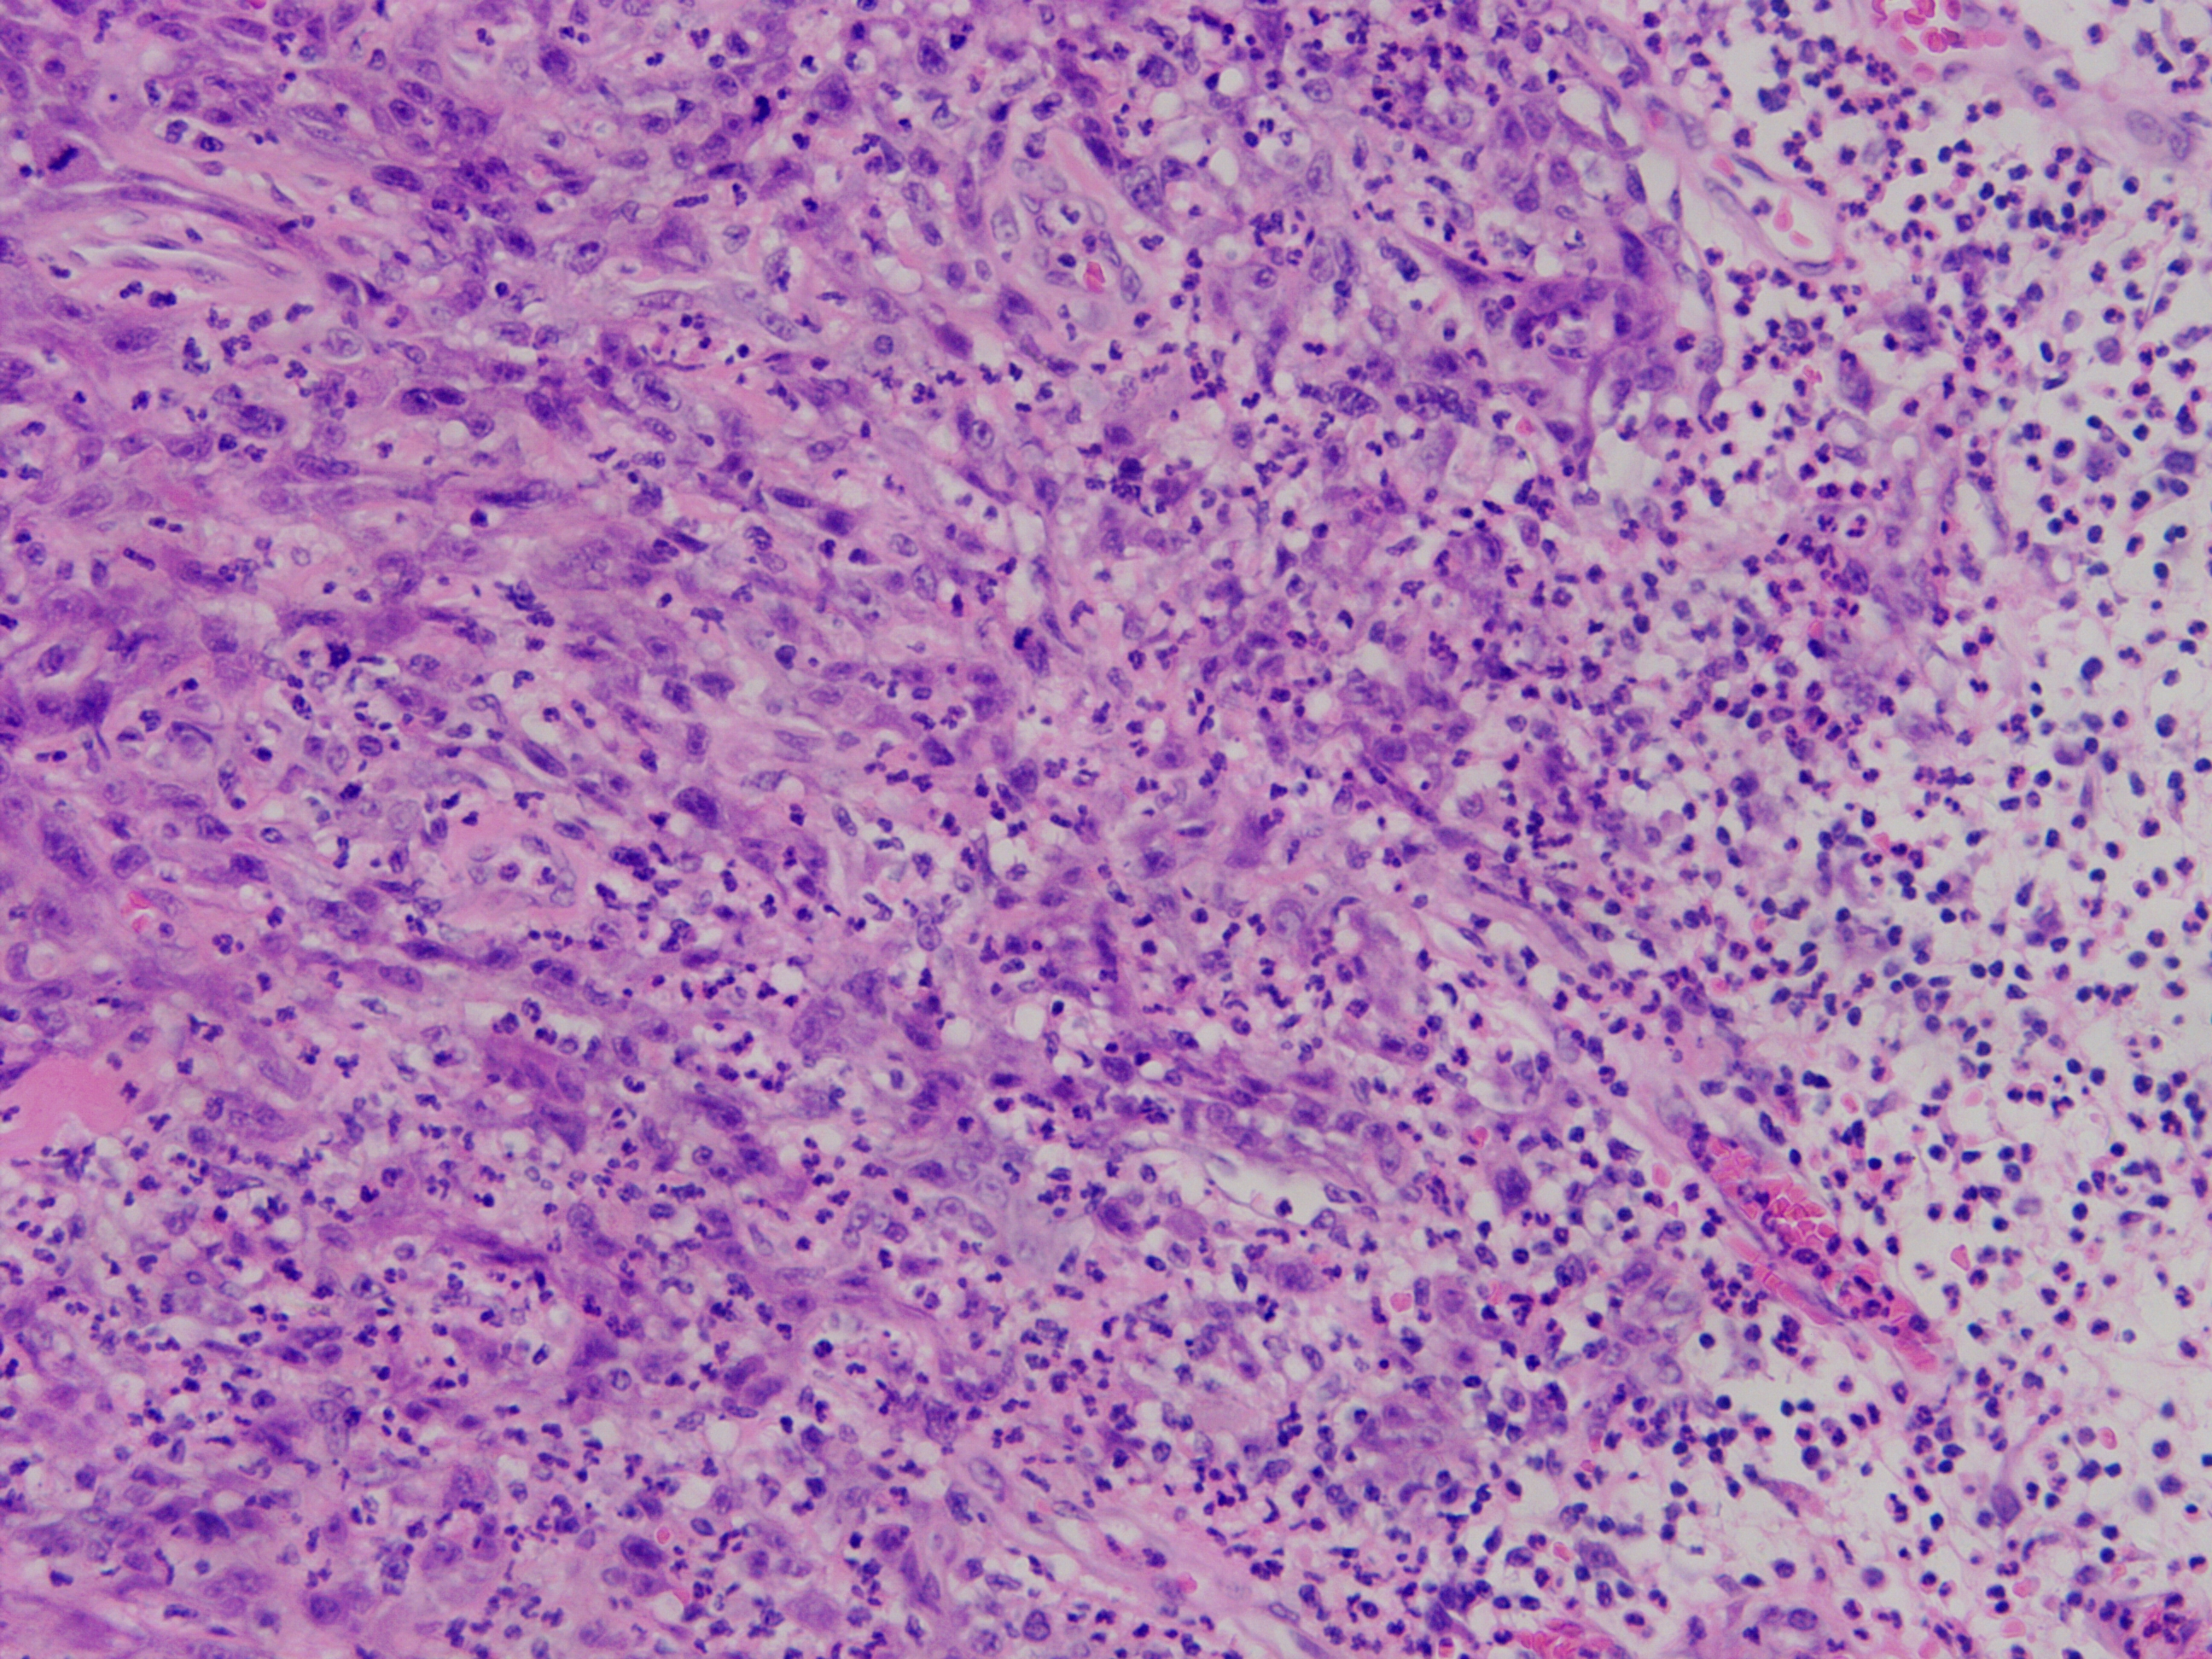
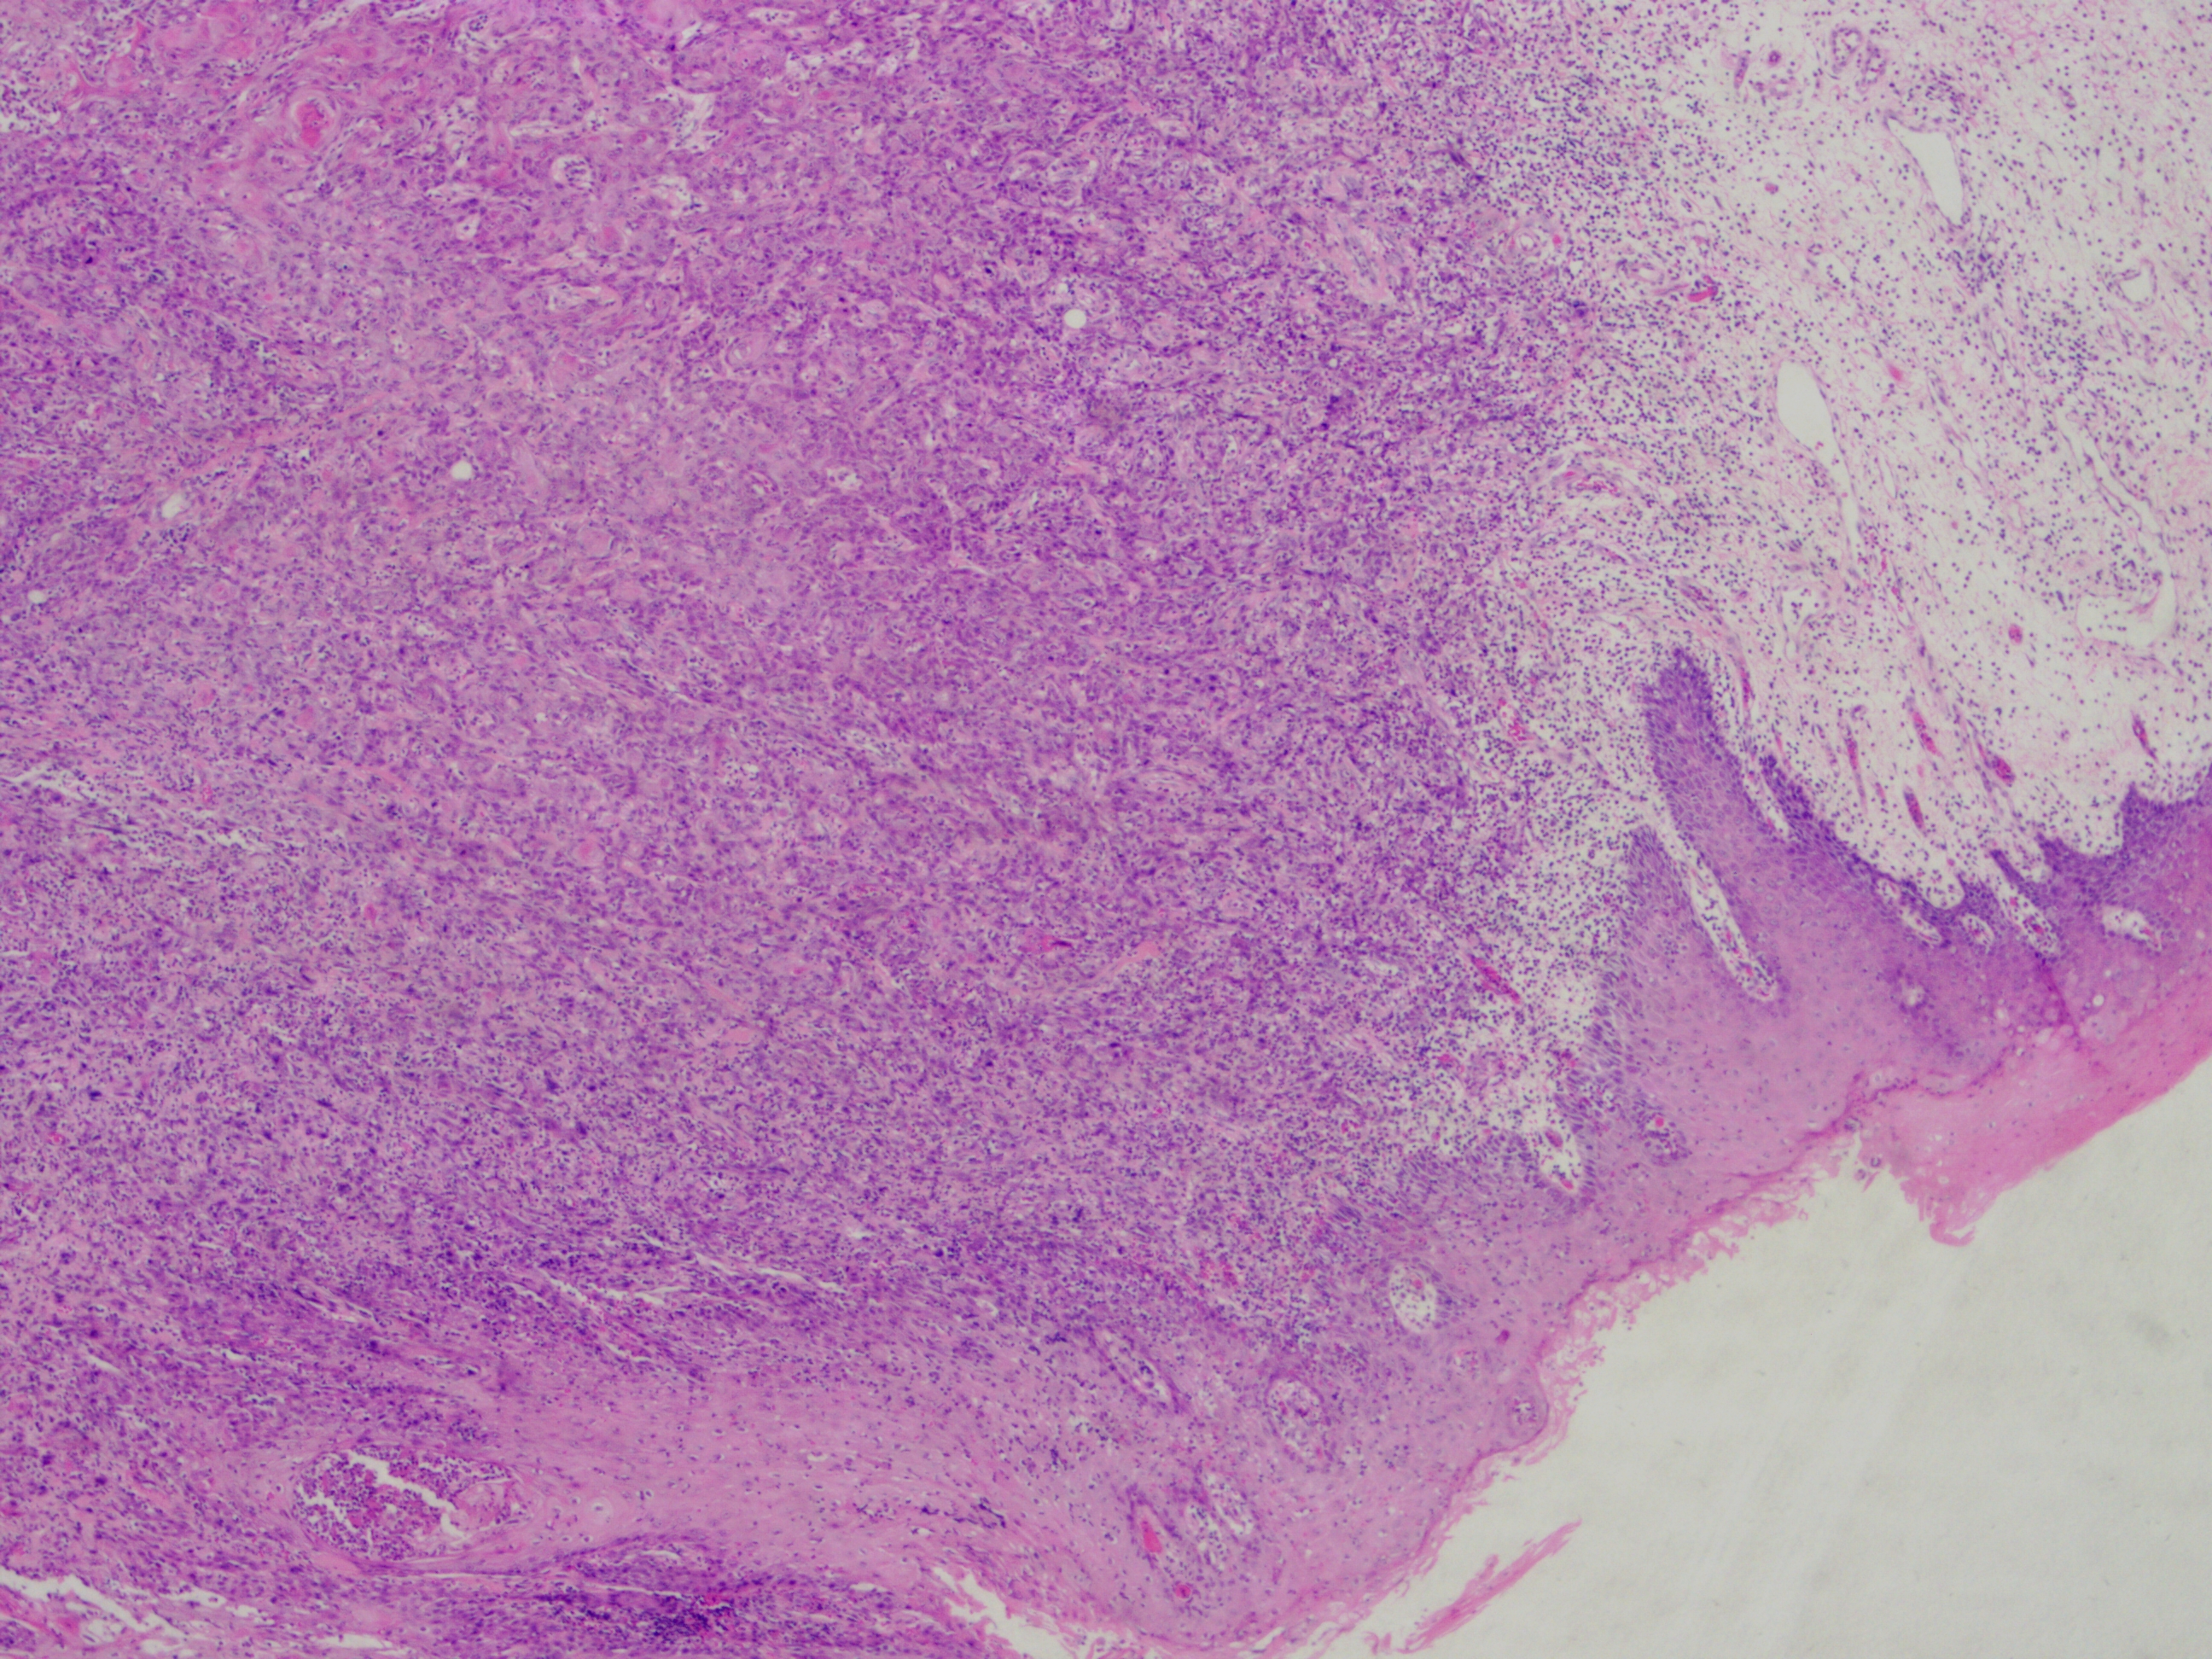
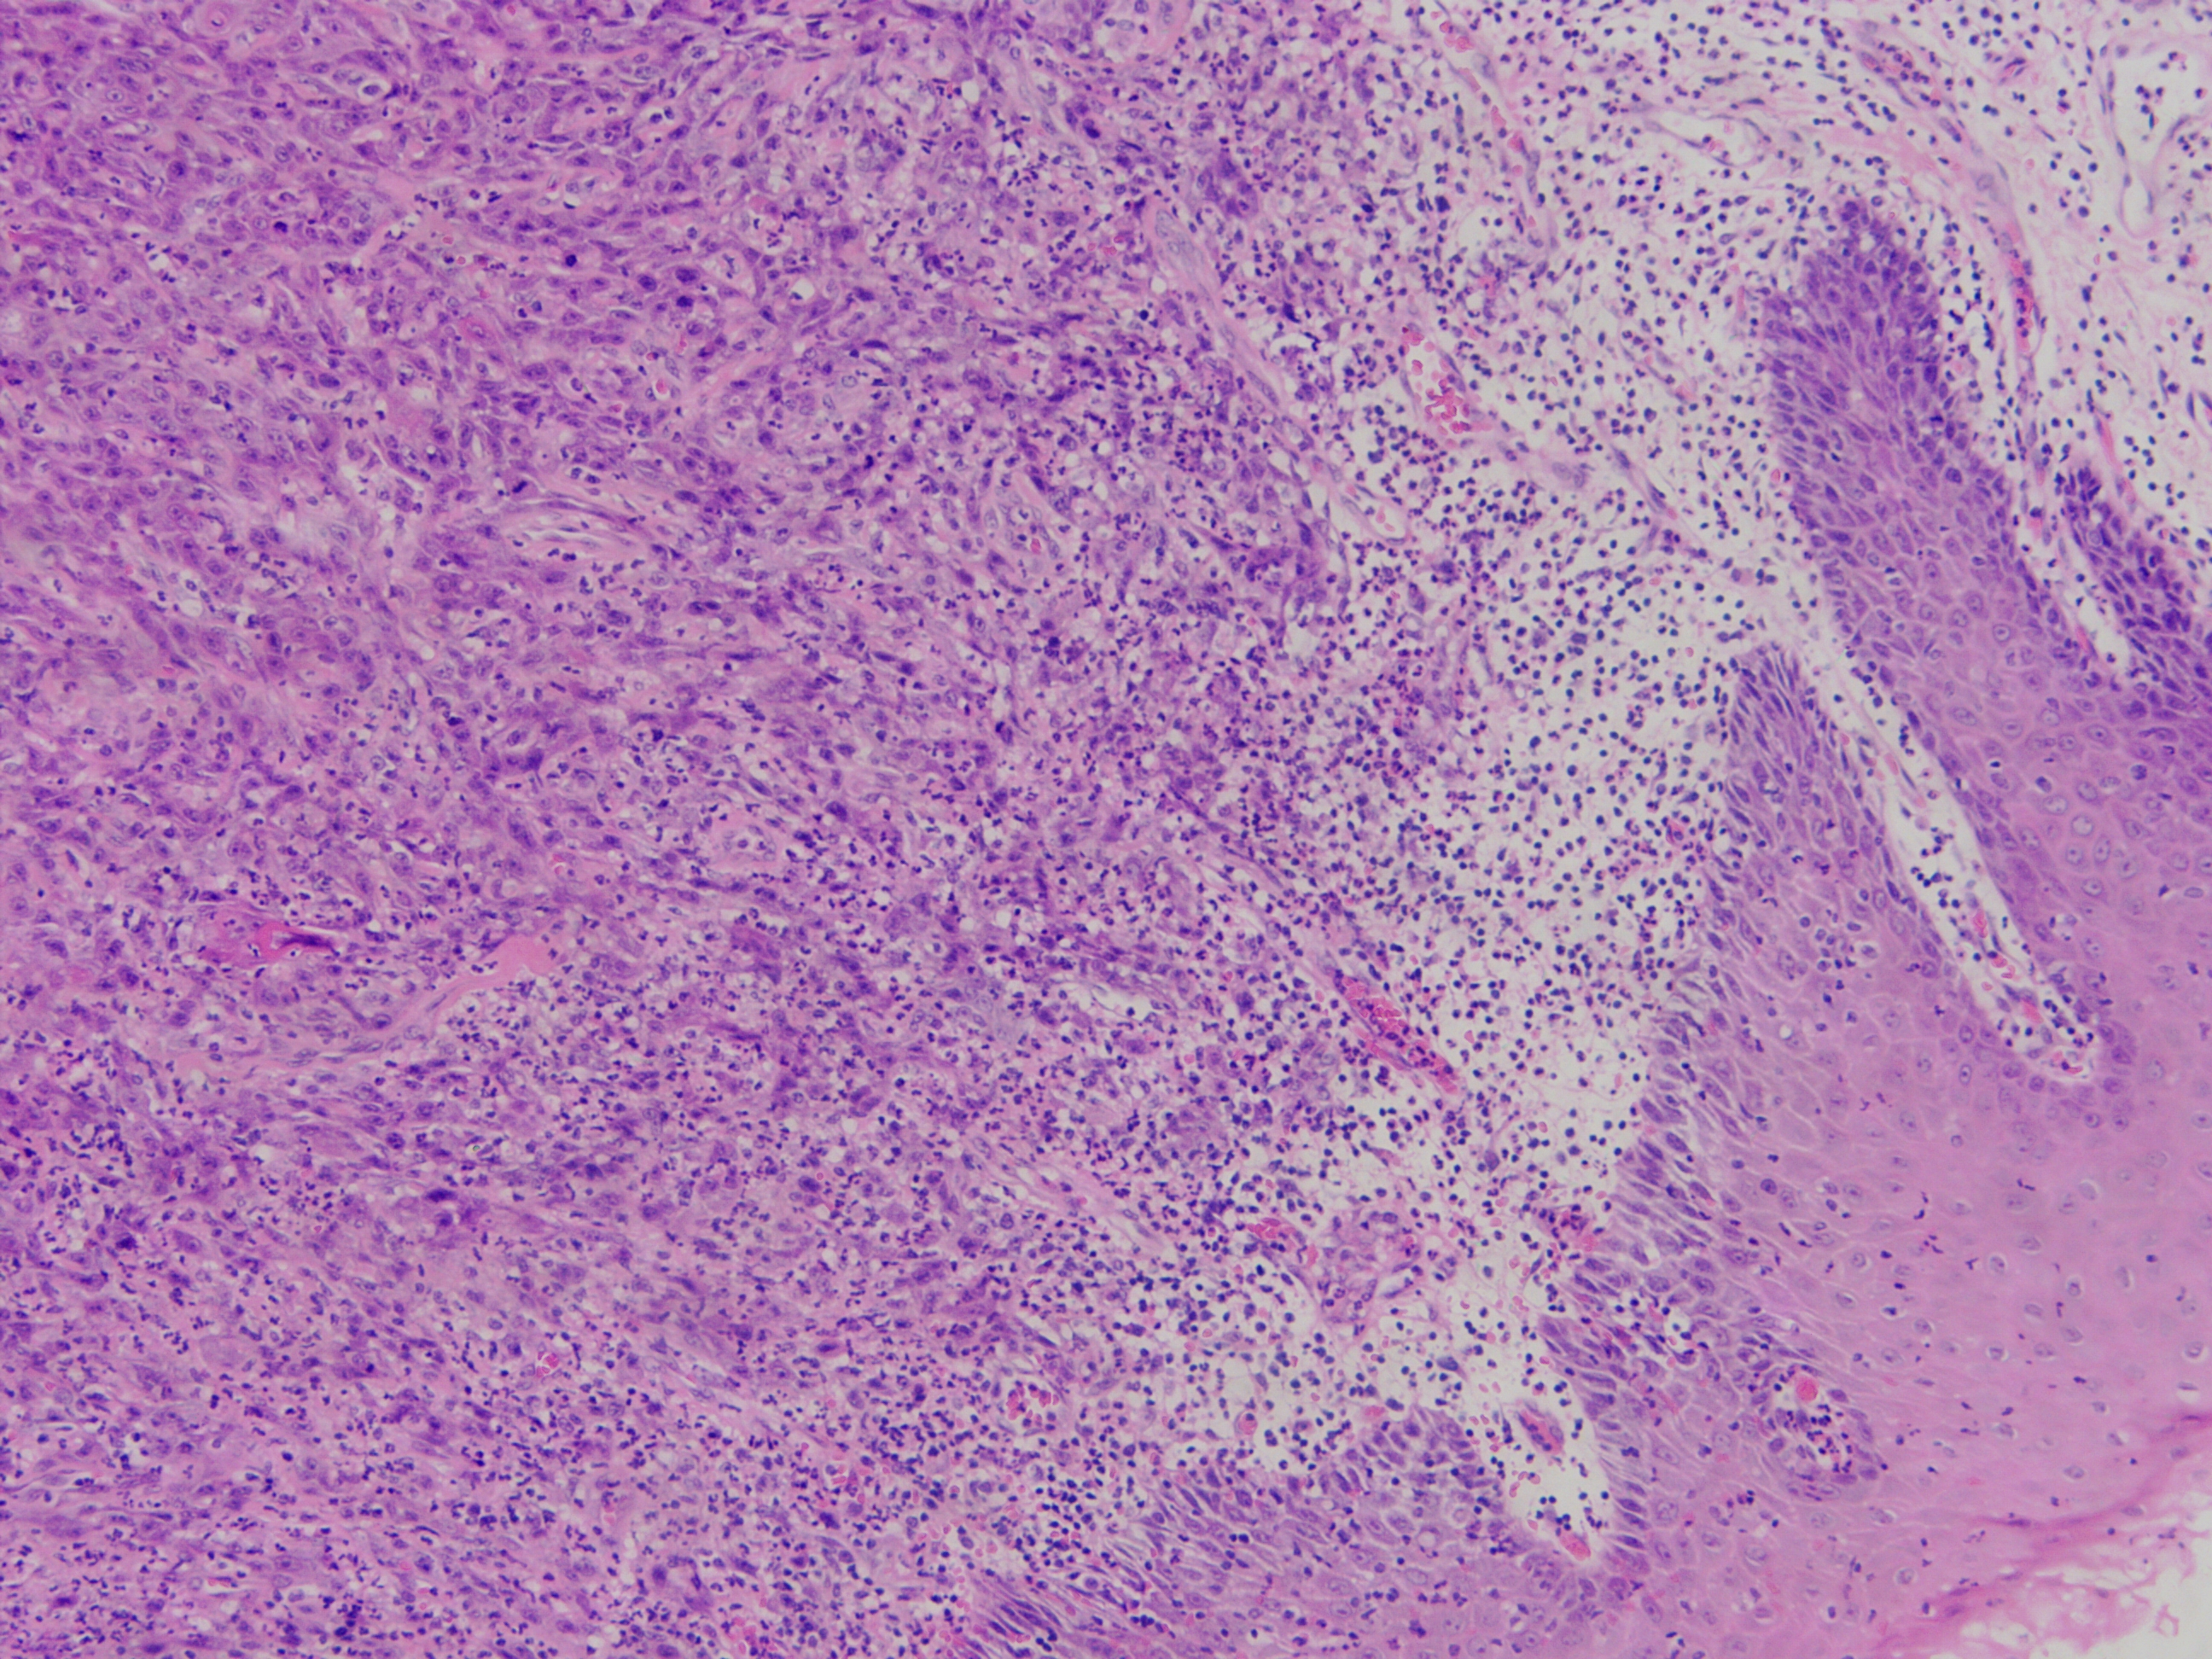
Three views of one area with objectives of 20×, 4× and 10×, in that order: a lesion removed from the gingiva or jaw, stained with H&E, showing the lesion.
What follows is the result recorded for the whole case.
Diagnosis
Poorly differentiated squamous cell carcinoma (G3).